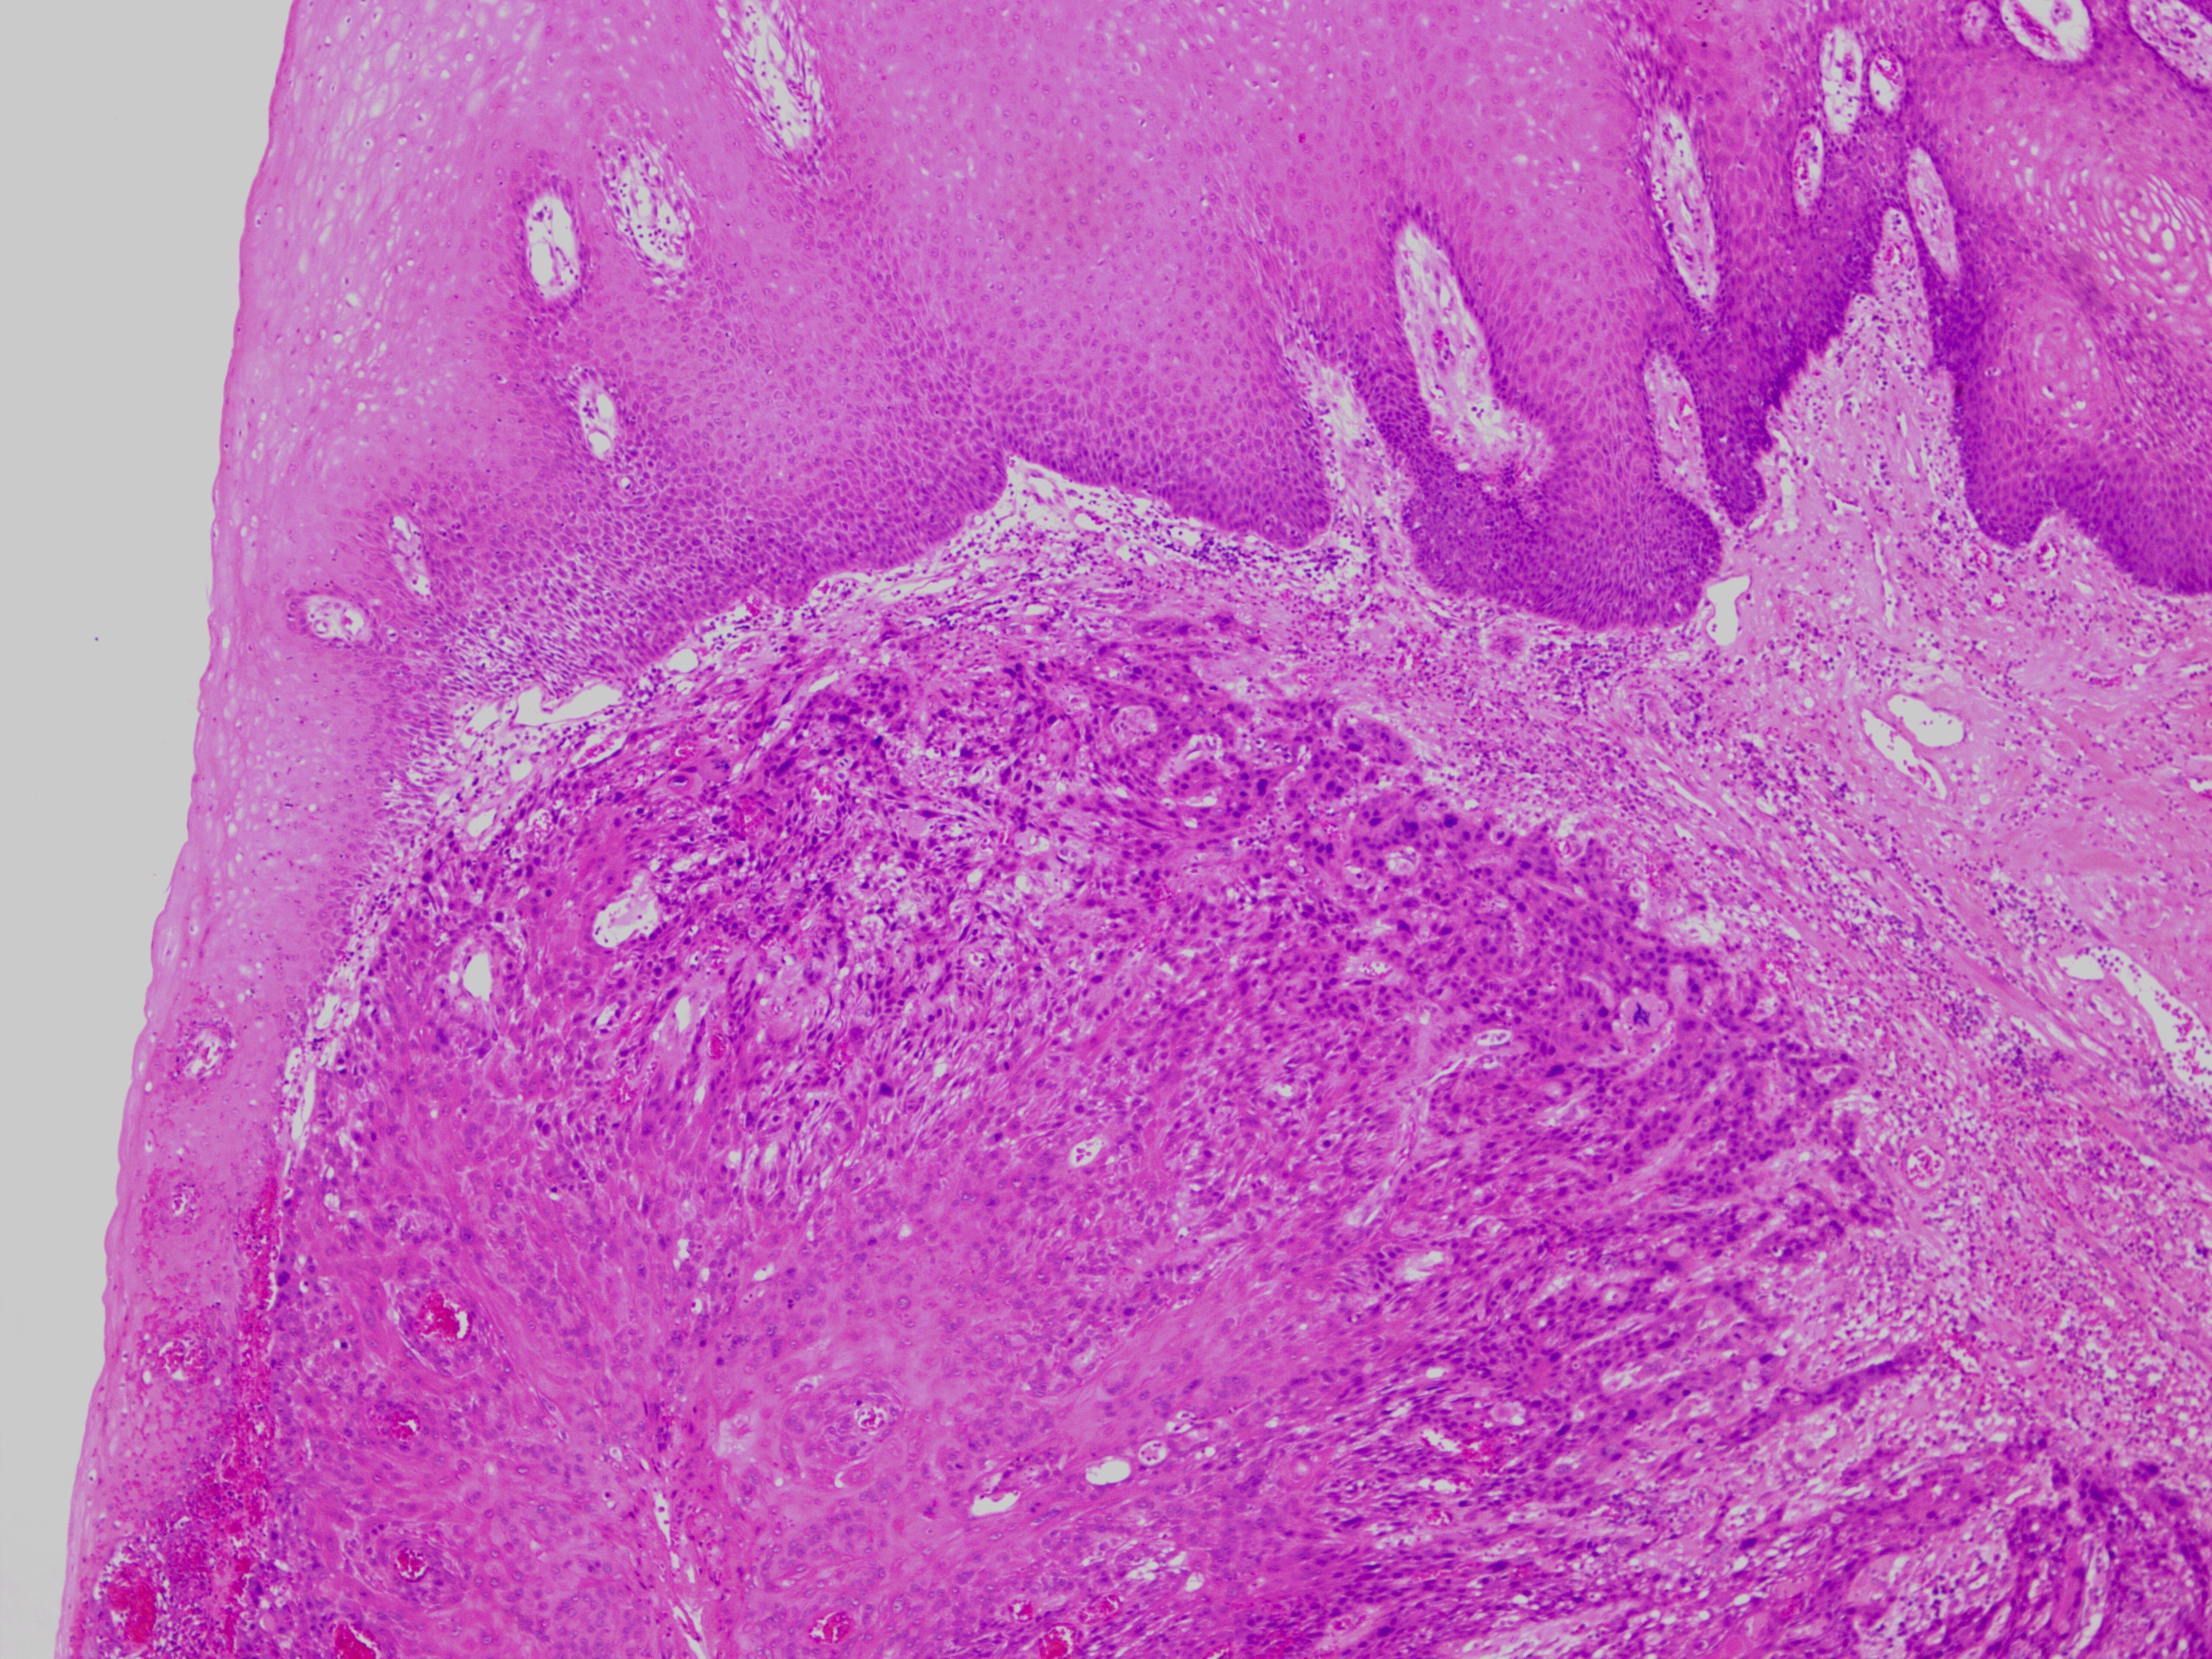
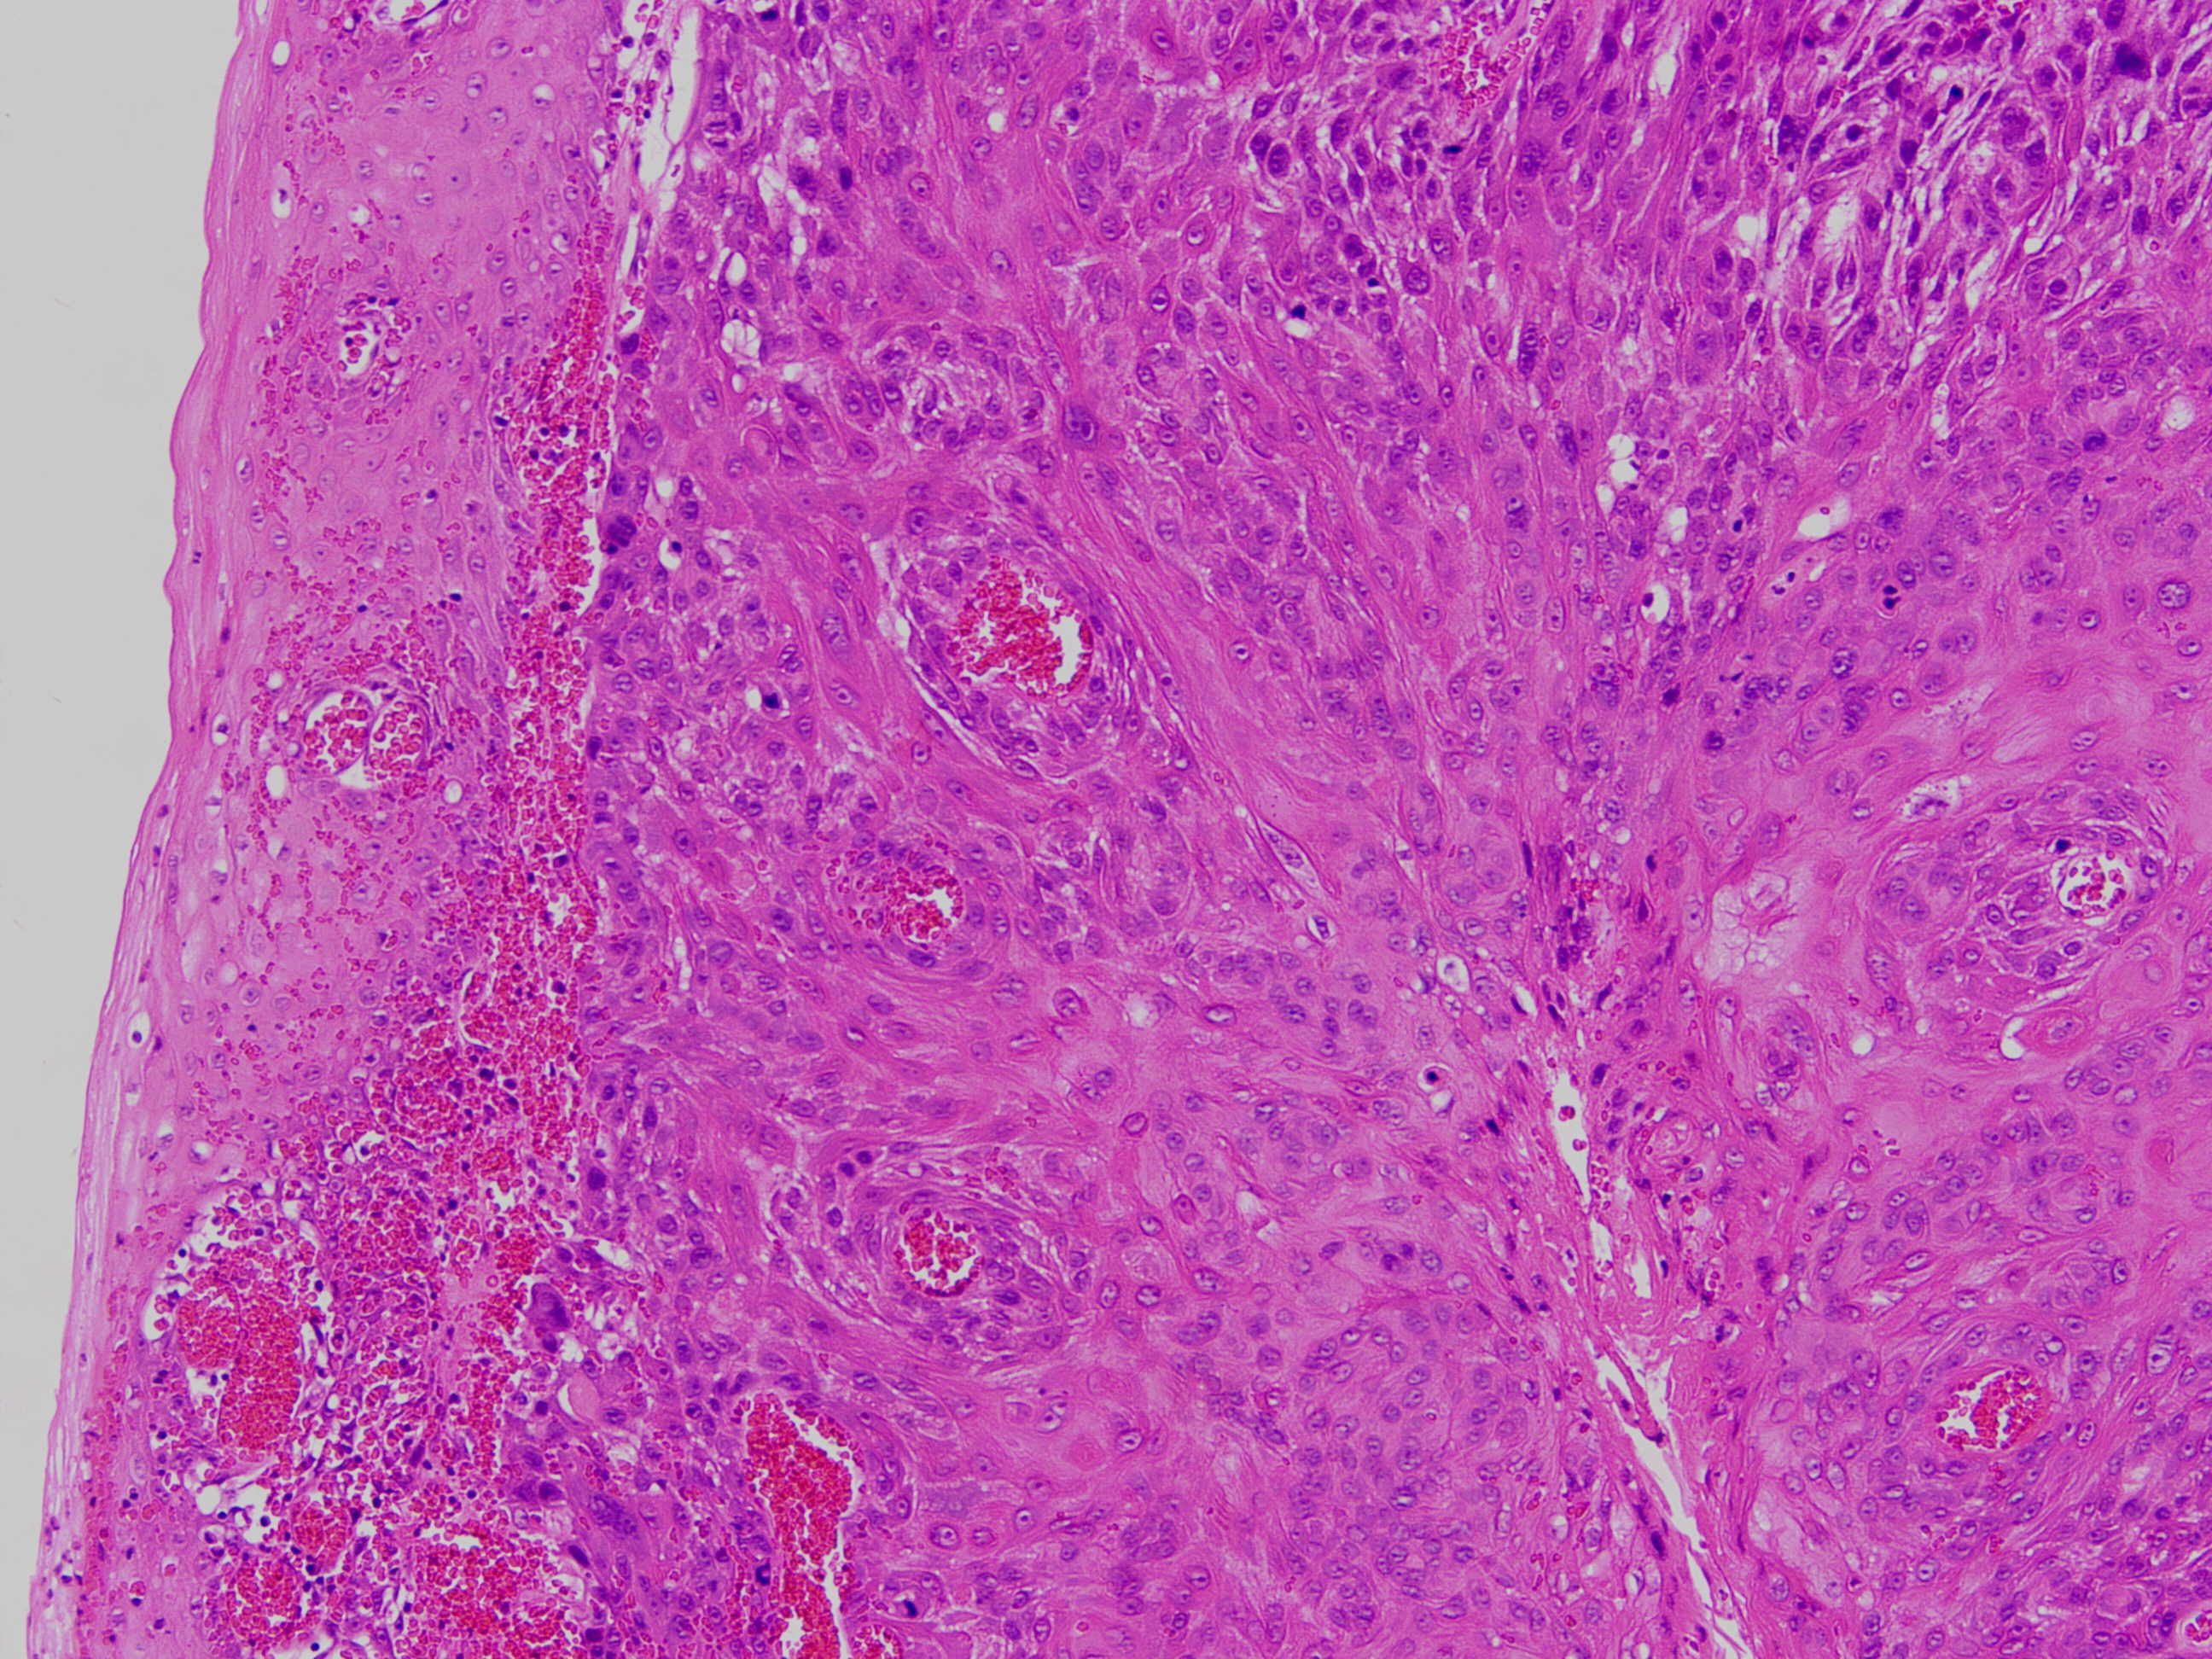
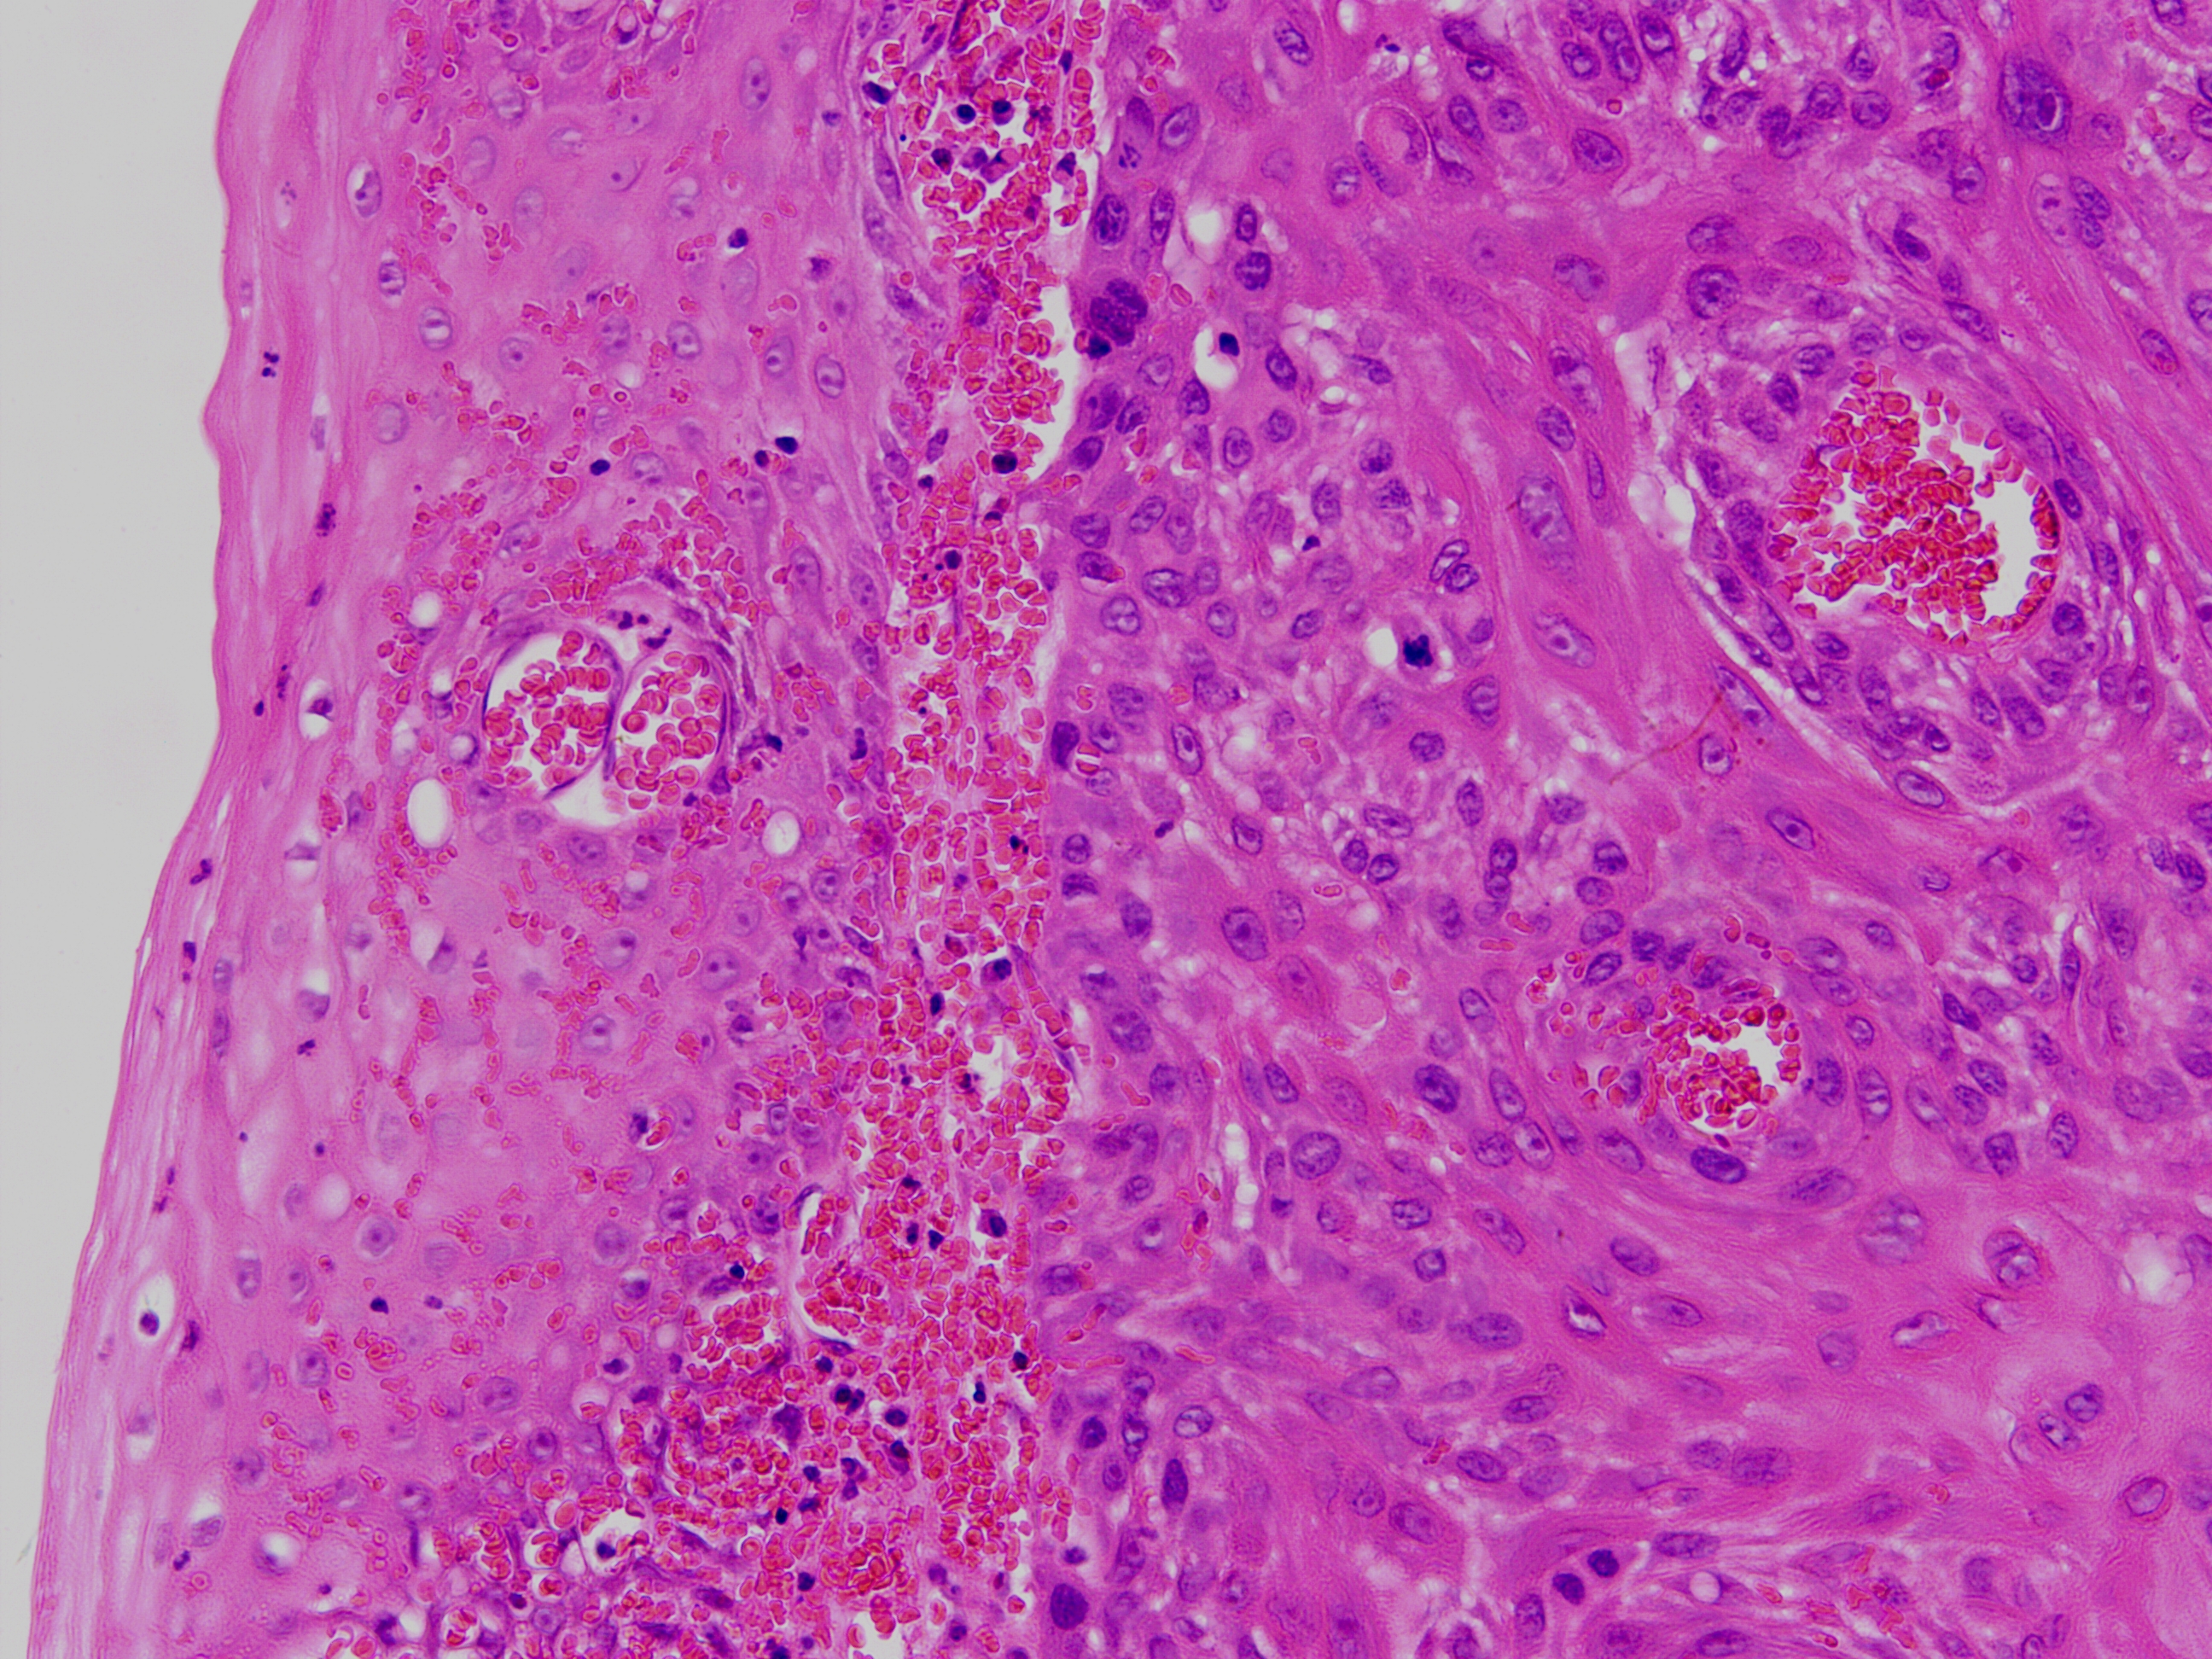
Histology of a lesion of the tongue (H&E). The pathologist photographed the lesion with objectives of 4×, 10× and 20×, in that order.
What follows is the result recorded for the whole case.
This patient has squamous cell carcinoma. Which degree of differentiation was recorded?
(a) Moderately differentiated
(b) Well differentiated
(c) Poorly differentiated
Answer: (a) Moderately differentiated.